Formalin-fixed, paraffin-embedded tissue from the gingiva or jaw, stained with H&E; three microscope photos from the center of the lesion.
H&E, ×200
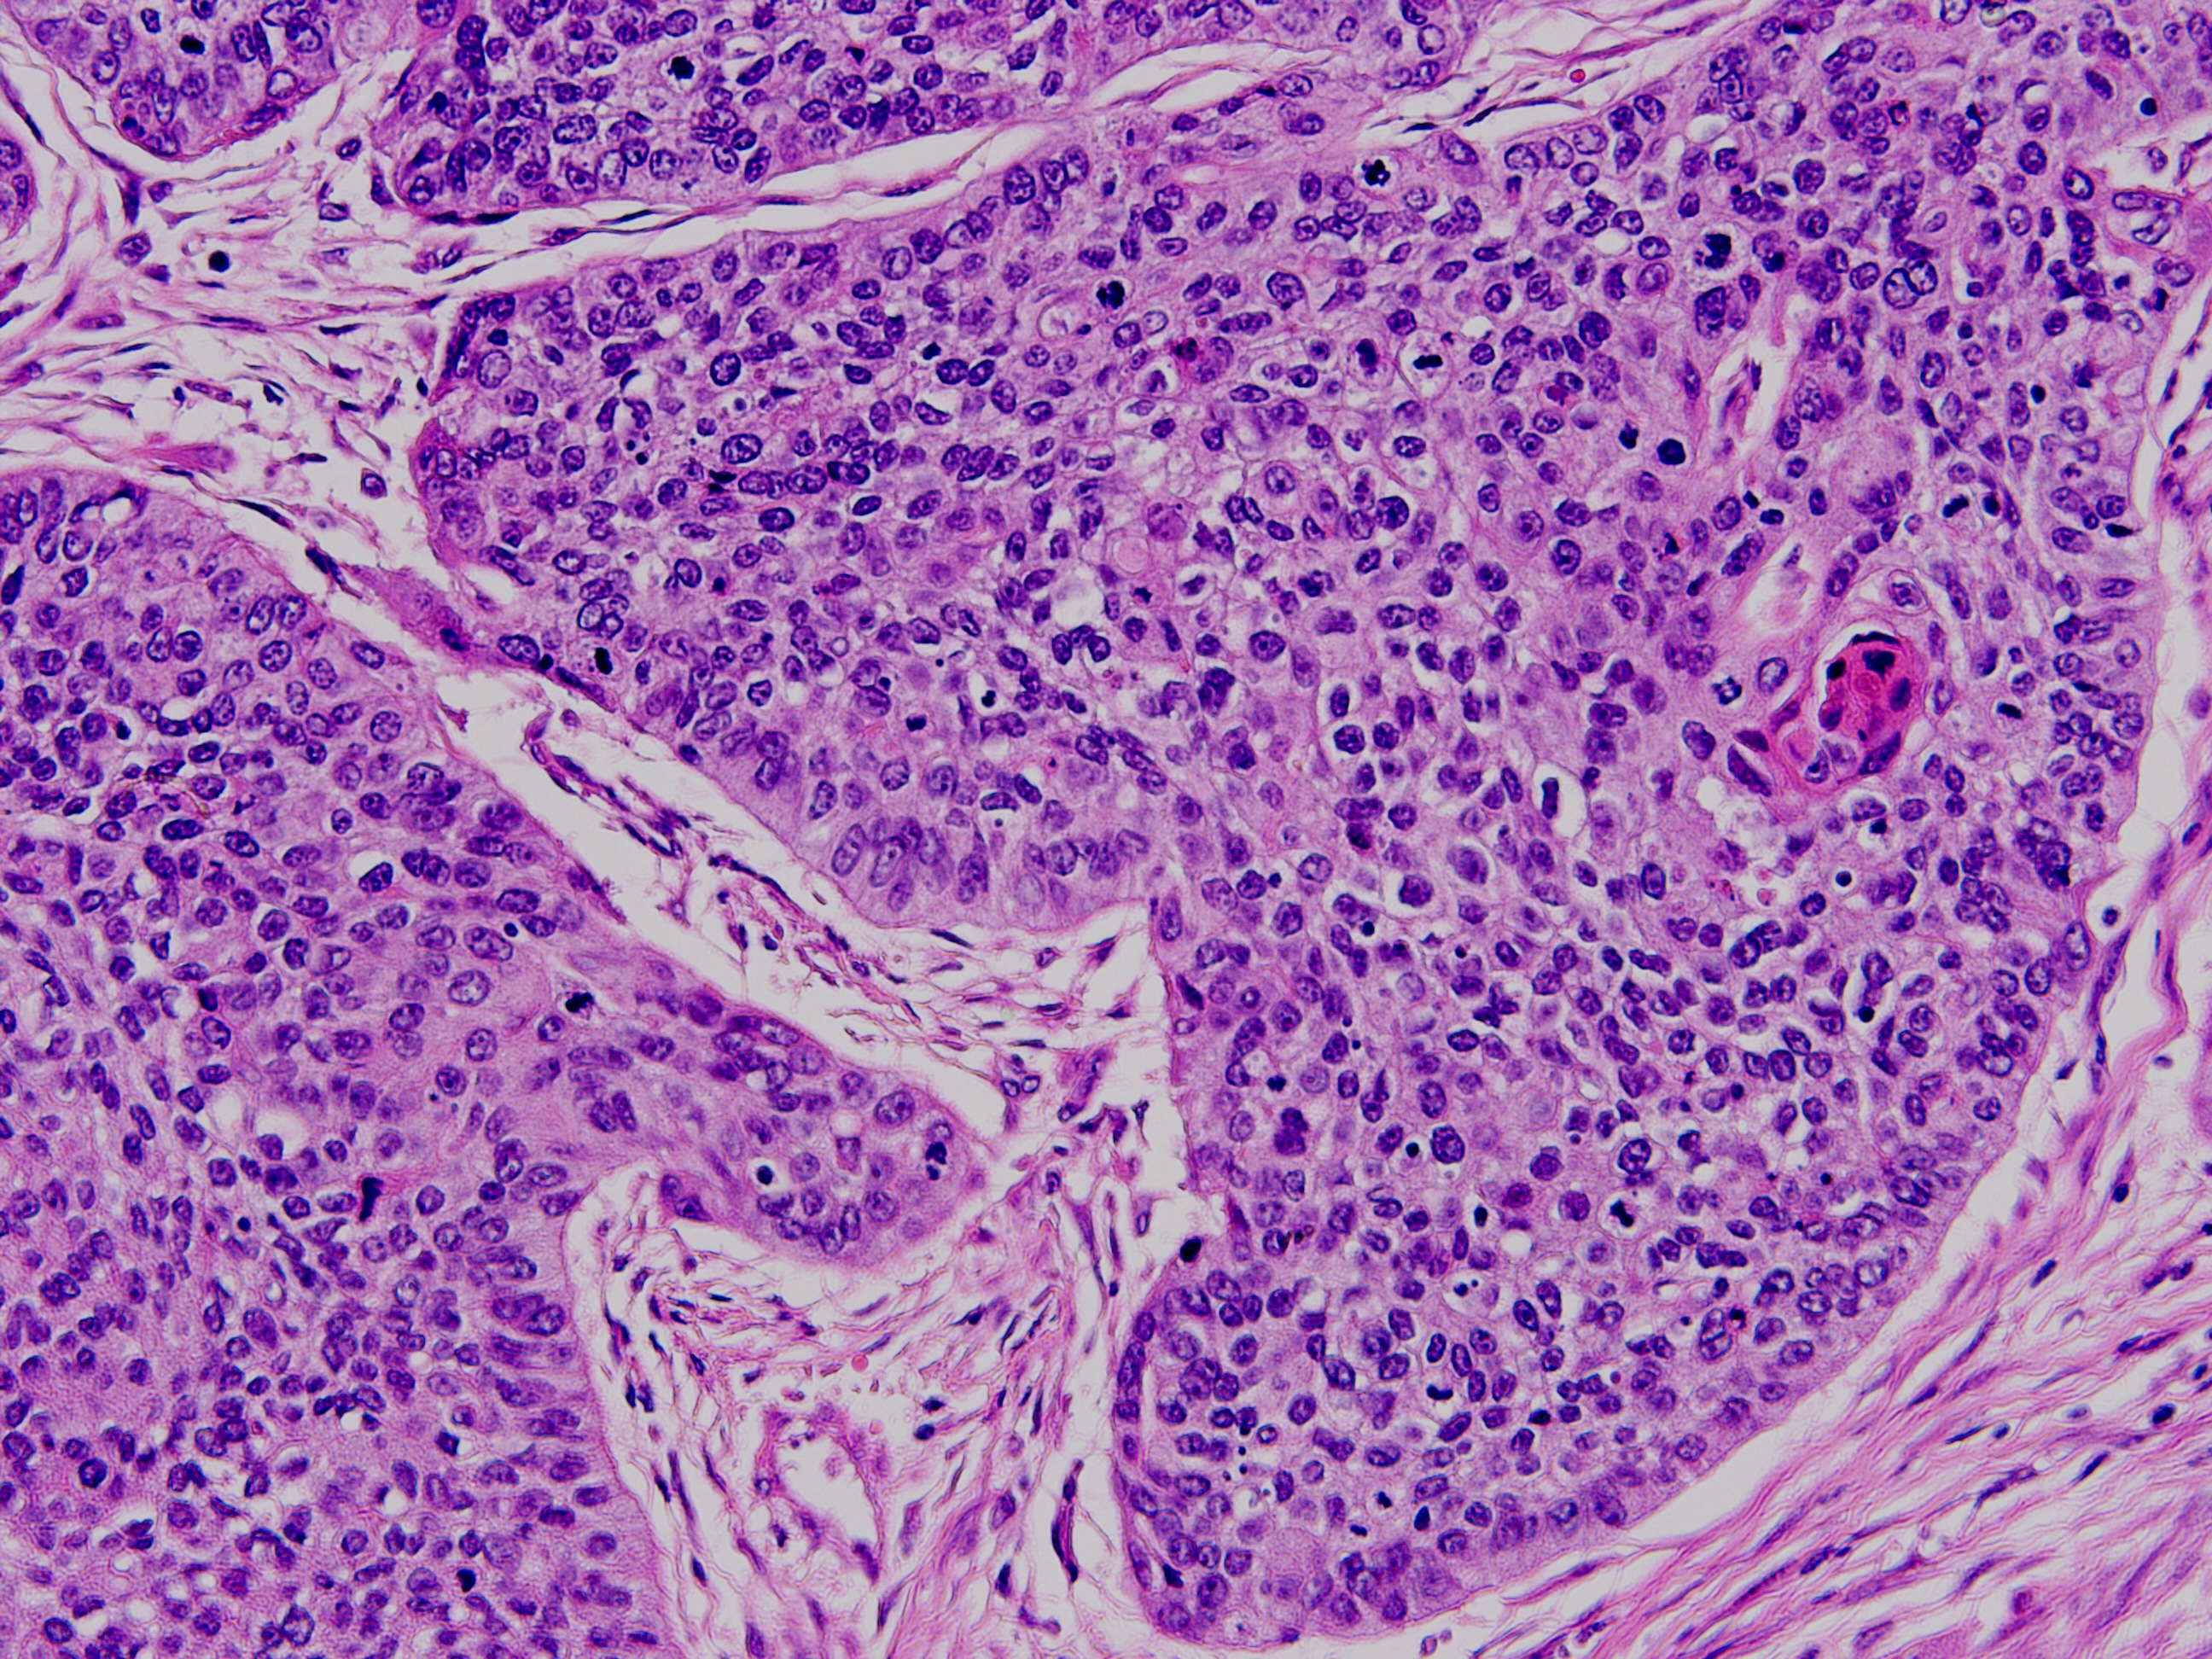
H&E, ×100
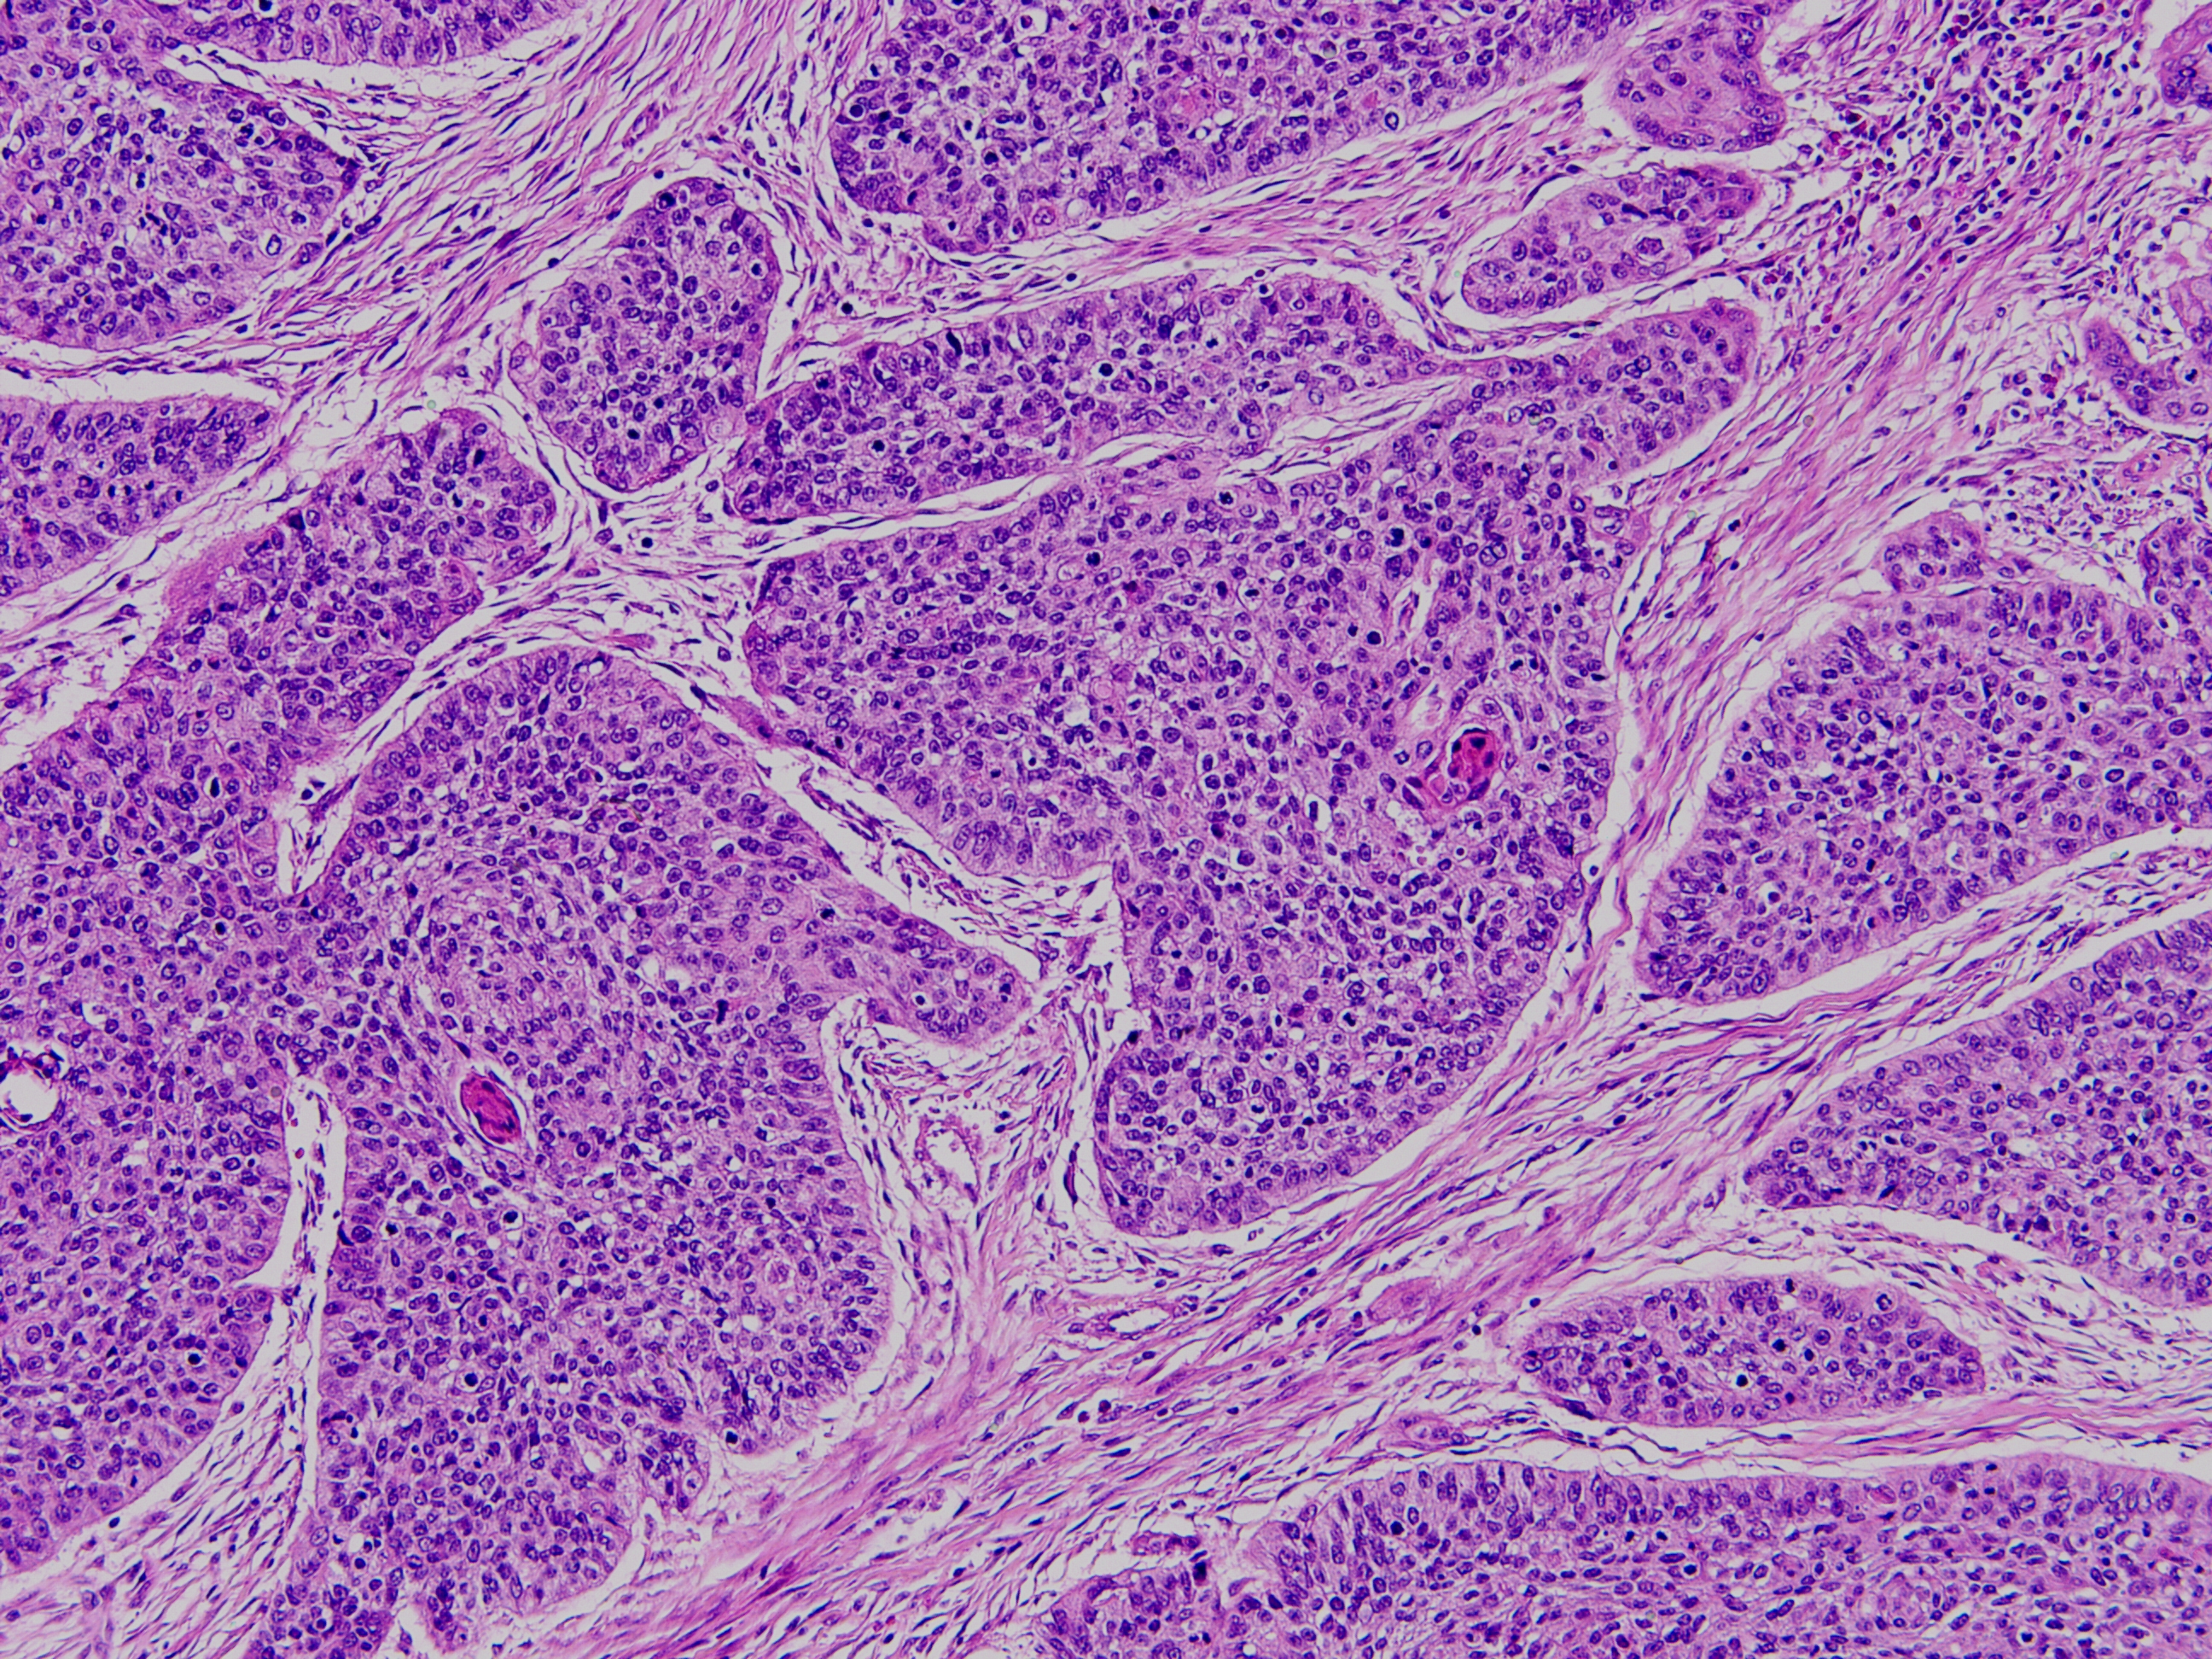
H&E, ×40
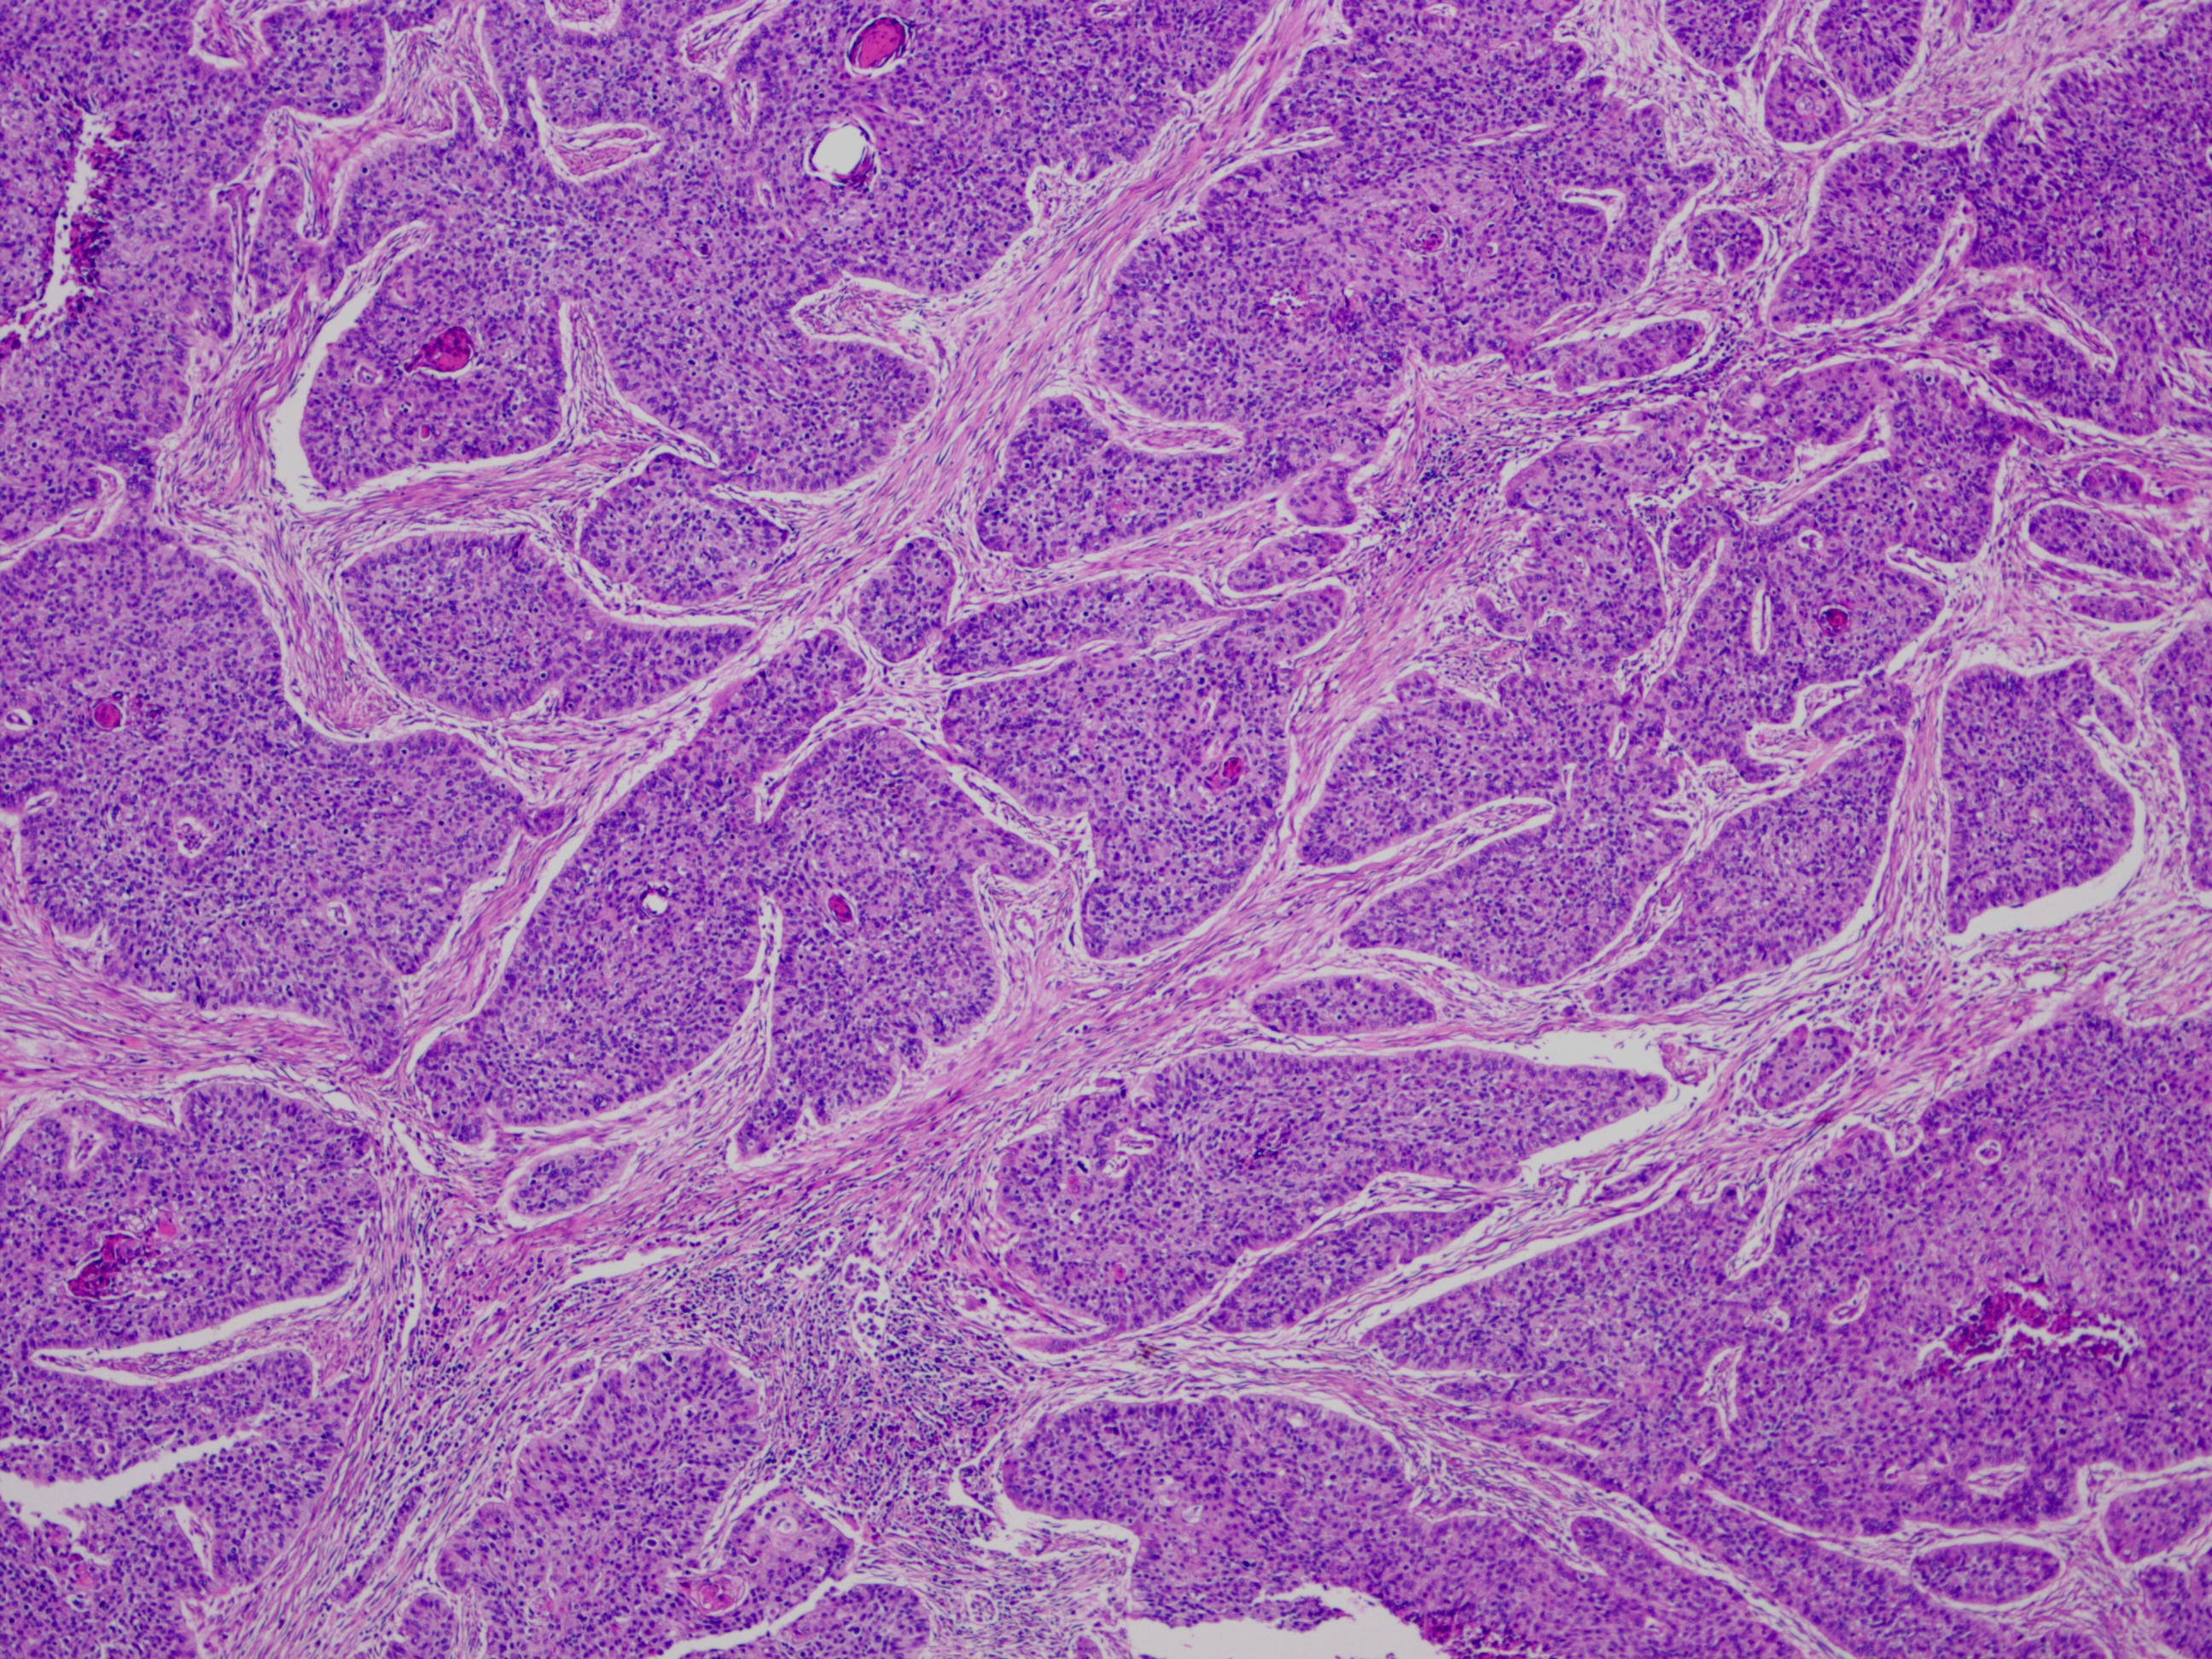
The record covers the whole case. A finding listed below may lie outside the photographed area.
Diagnosis: squamous cell carcinoma
Histologic grade: moderately differentiated
Perineural invasion: not recorded
Intravascular tumor emboli: not recorded
Lymph node metastasis: not recorded
Resection margin: clear of tumor